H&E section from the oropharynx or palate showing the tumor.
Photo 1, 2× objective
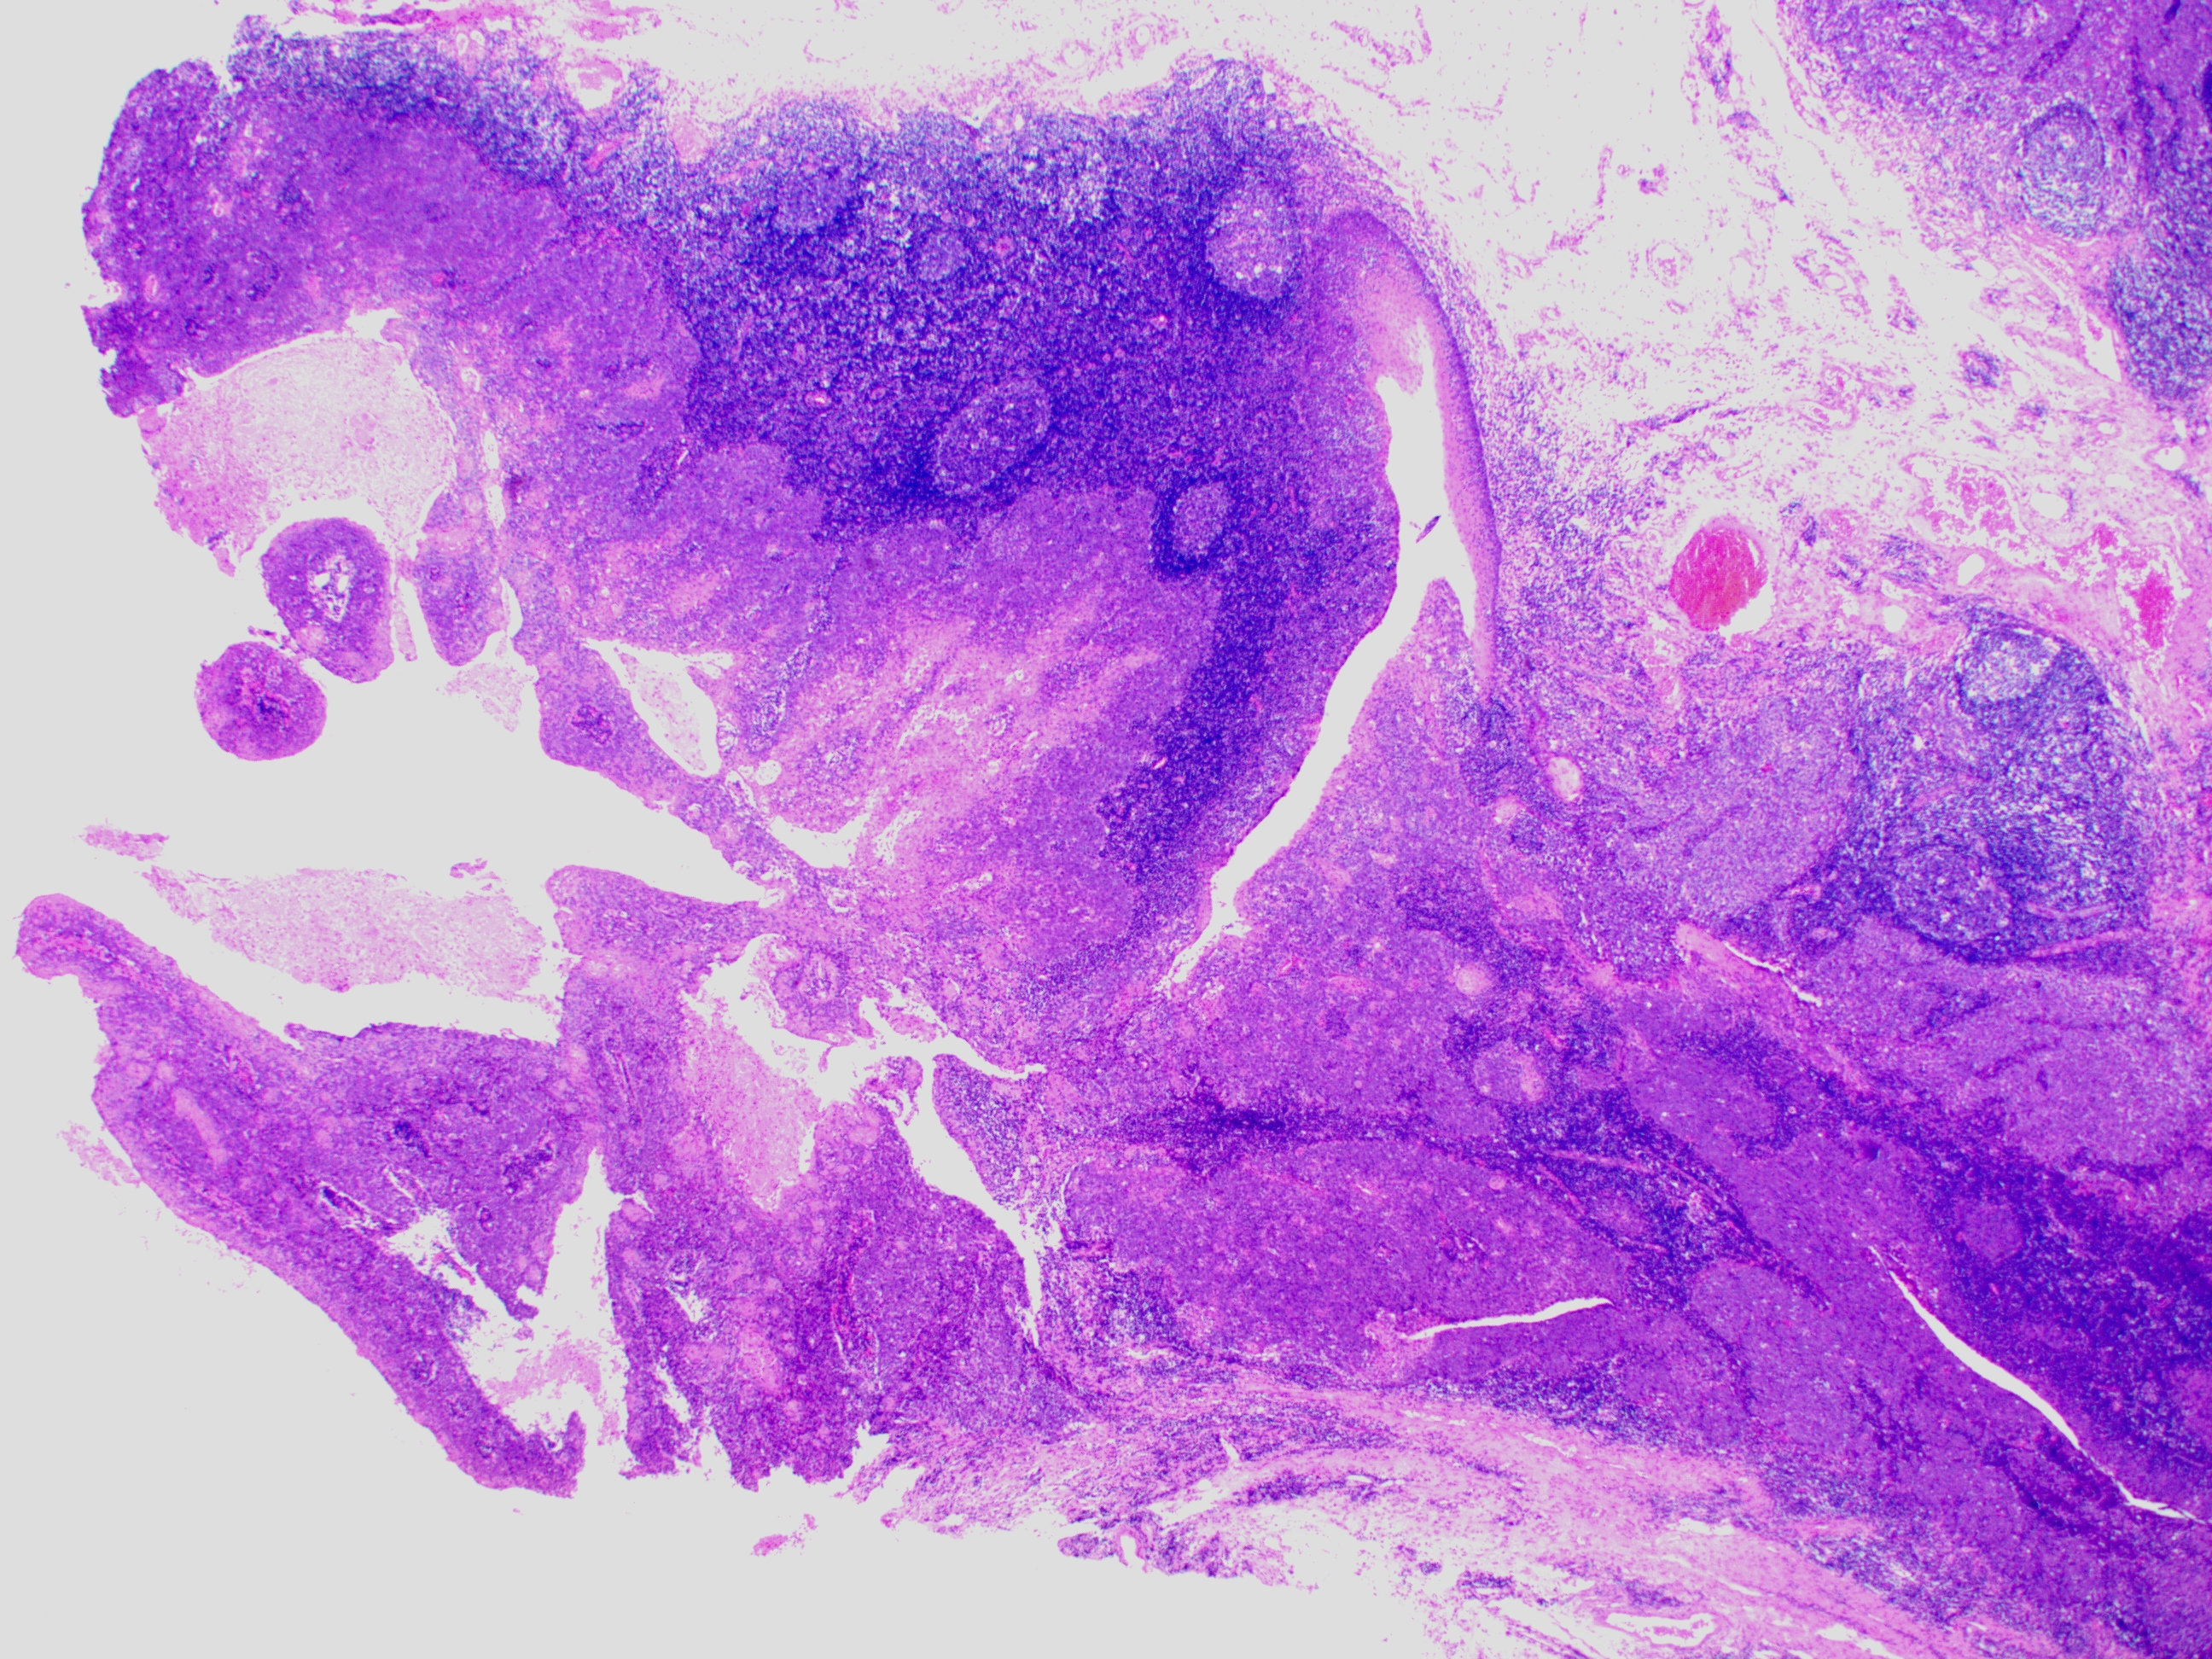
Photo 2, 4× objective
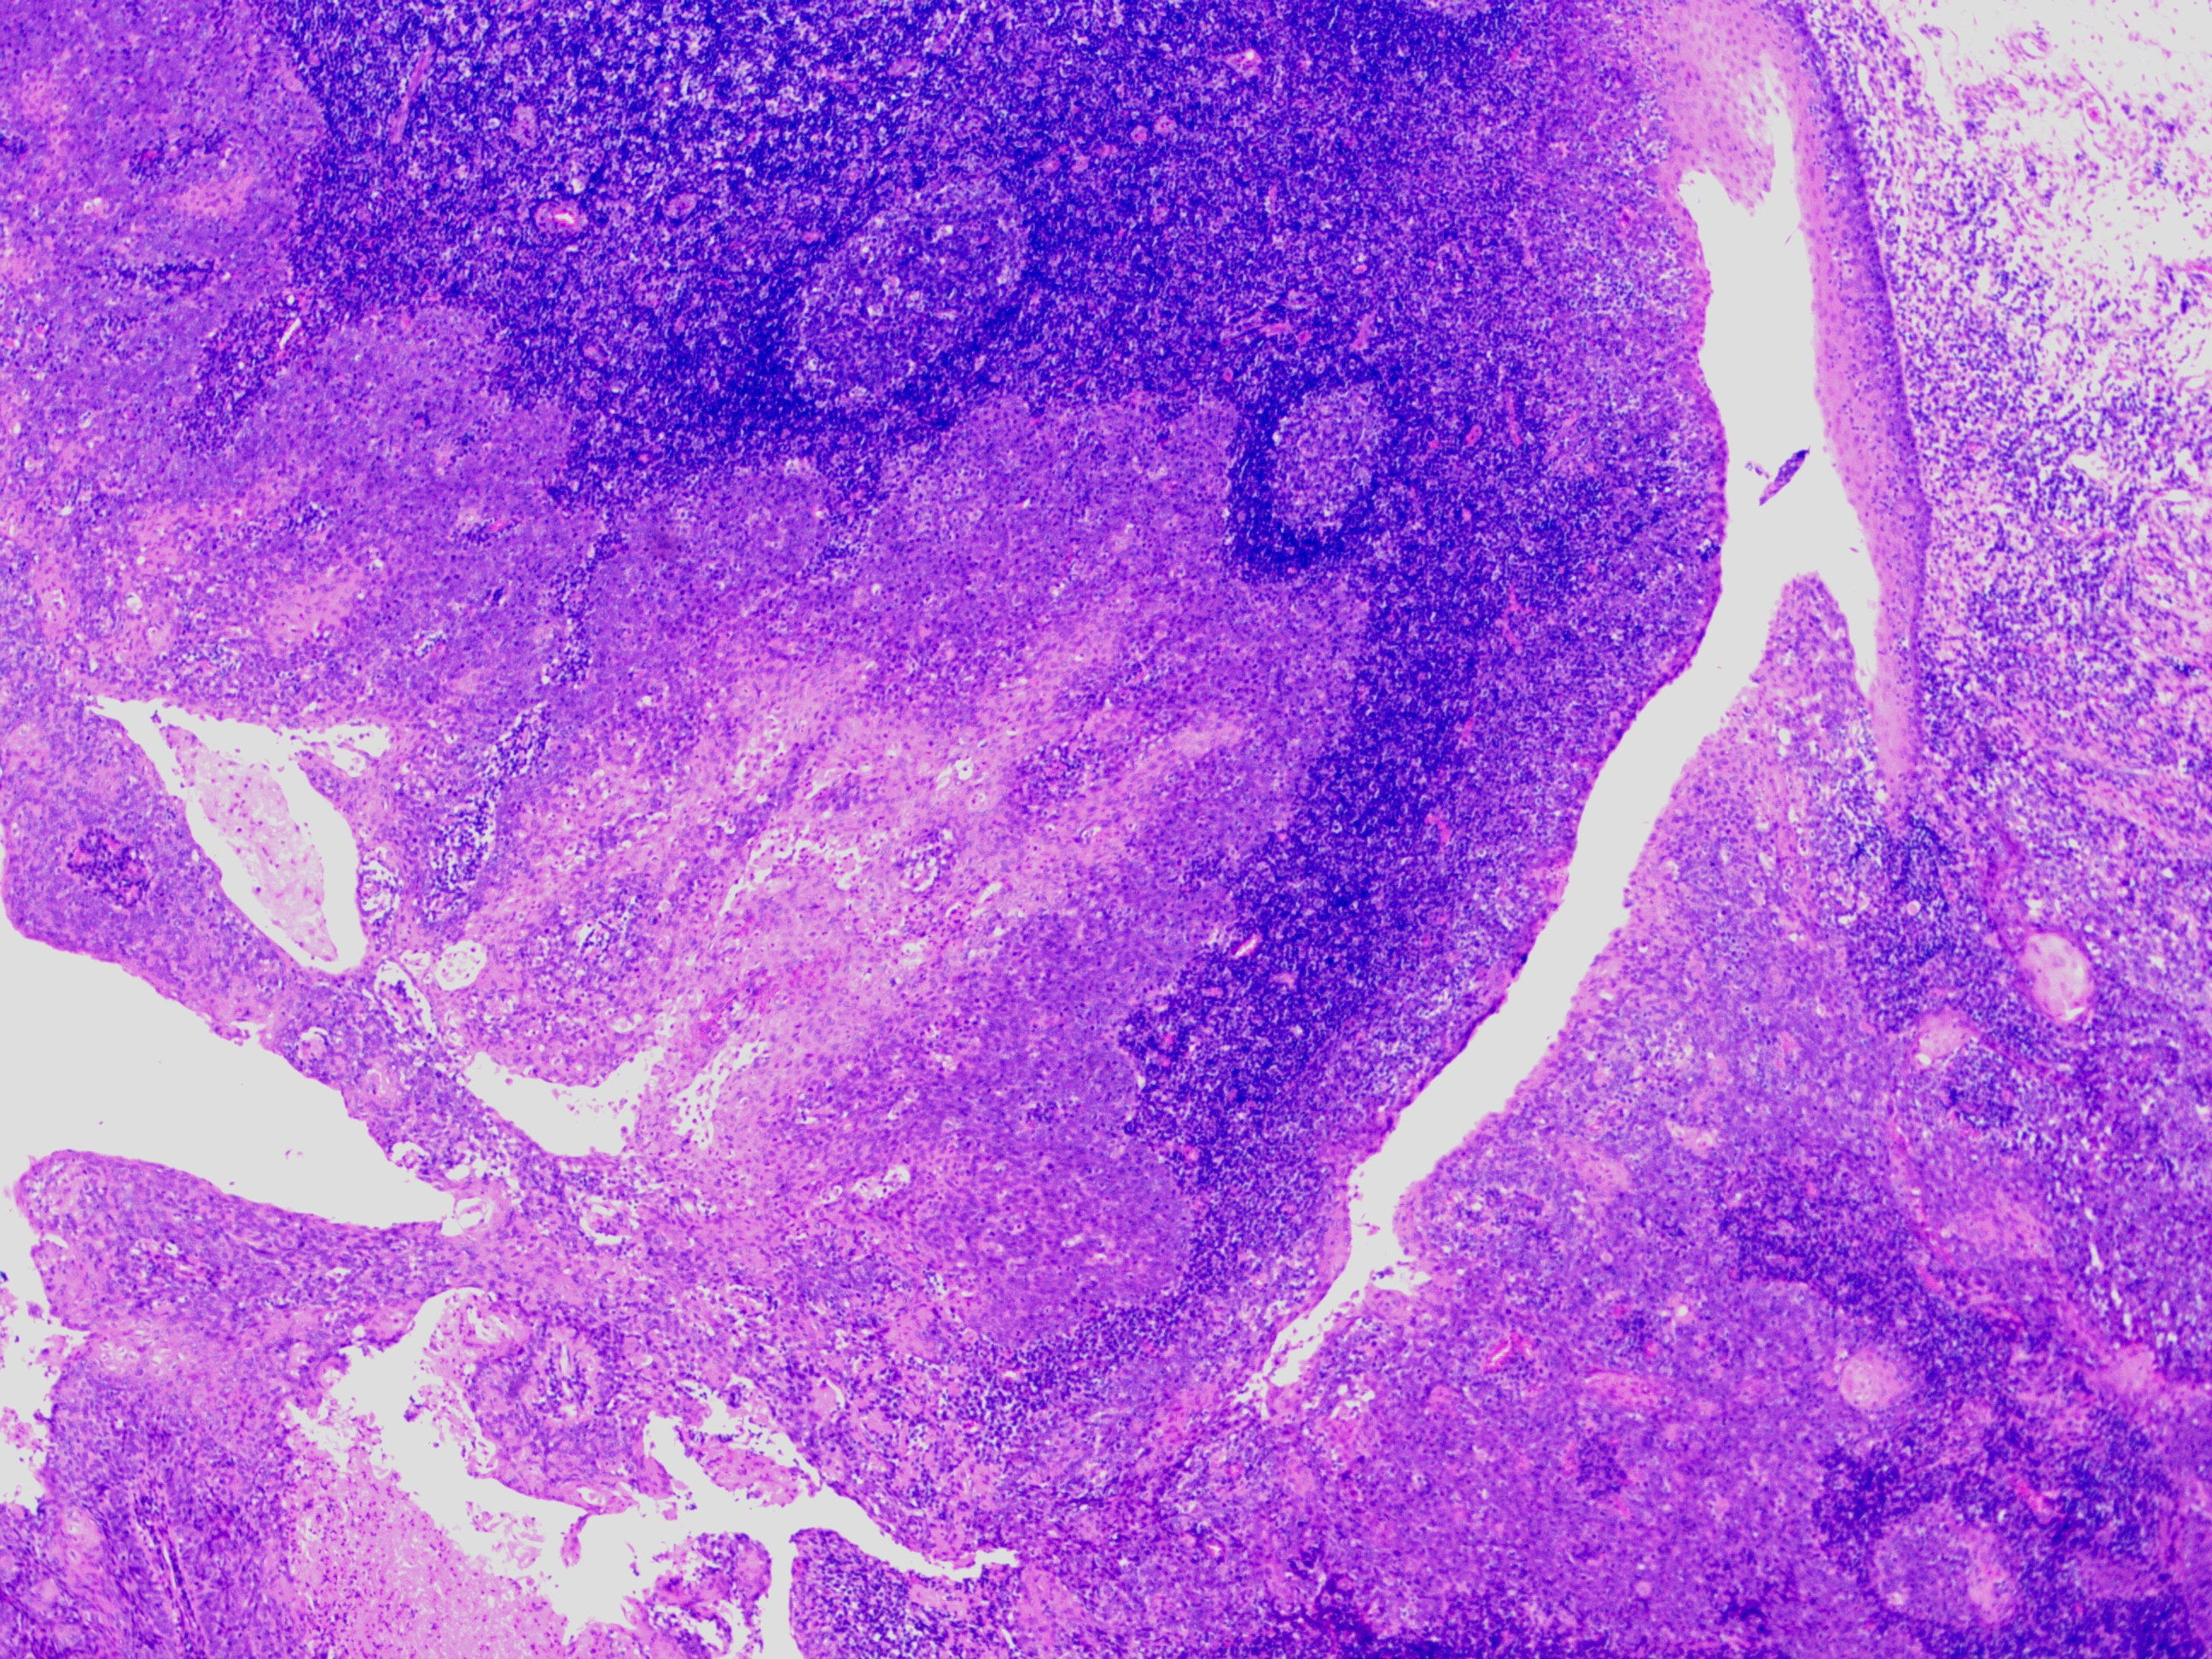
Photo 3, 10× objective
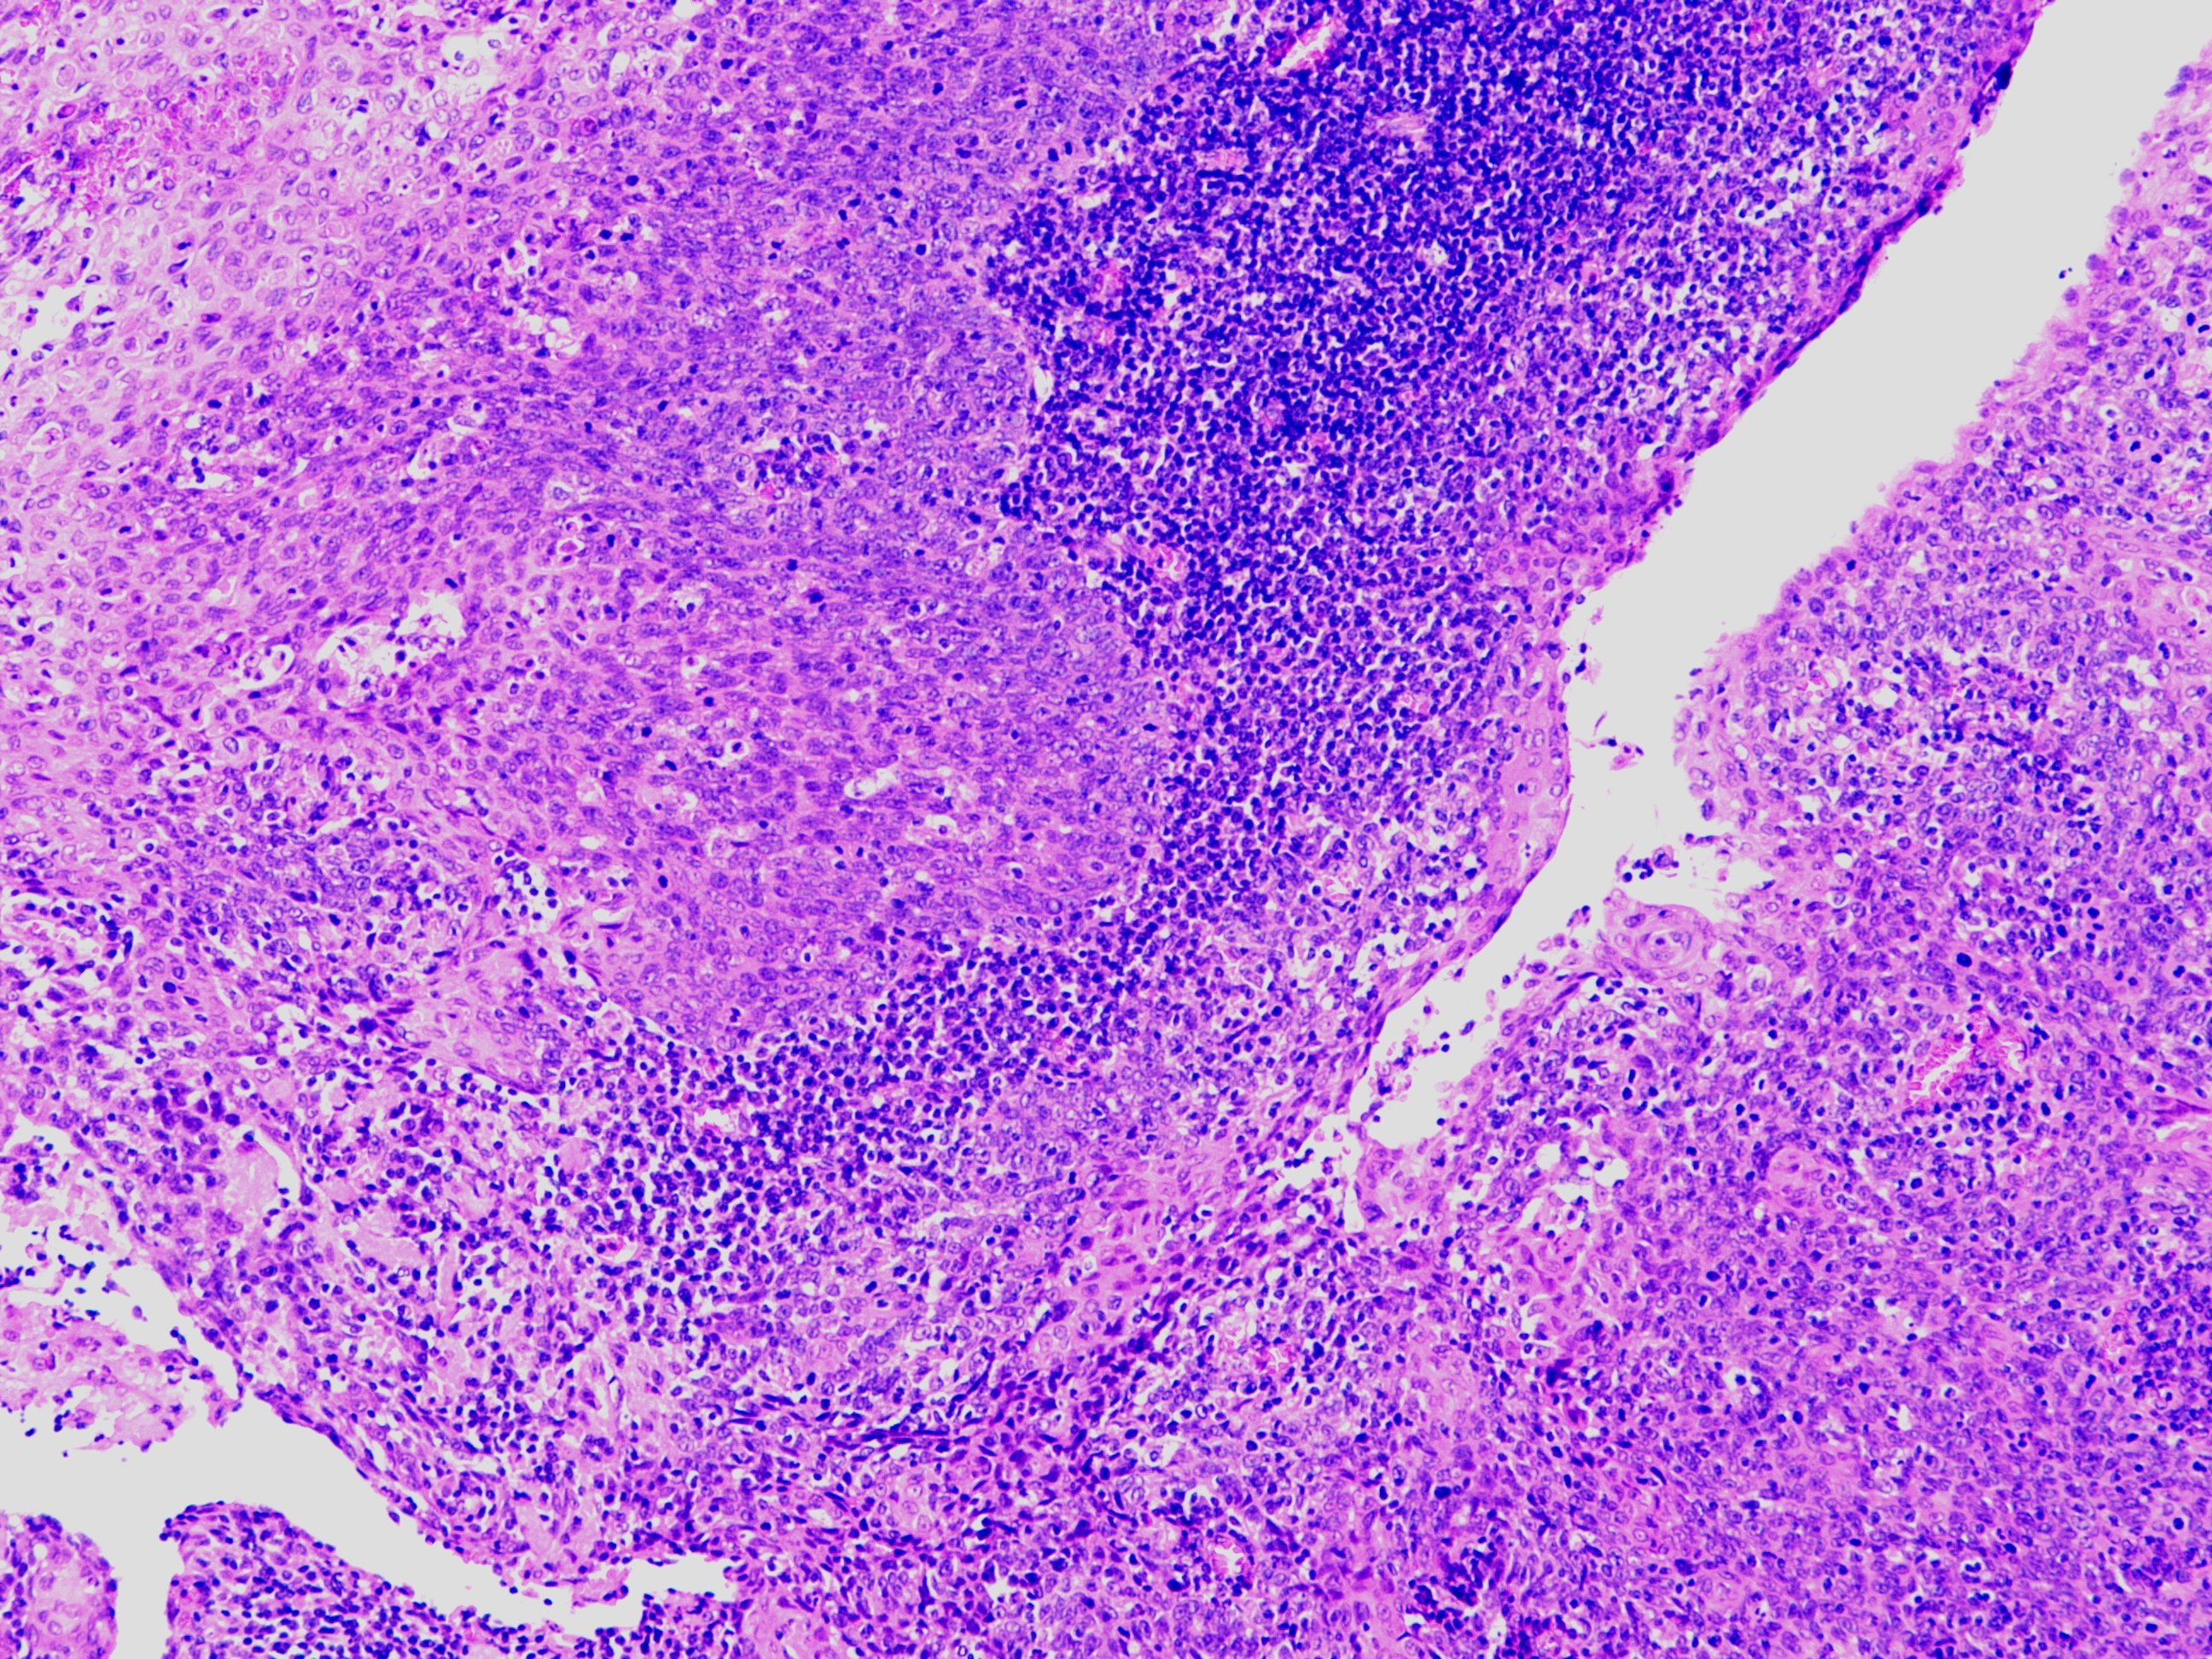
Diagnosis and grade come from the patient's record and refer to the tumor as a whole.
Diagnosis: squamous cell carcinoma
Histologic grade: poorly differentiated